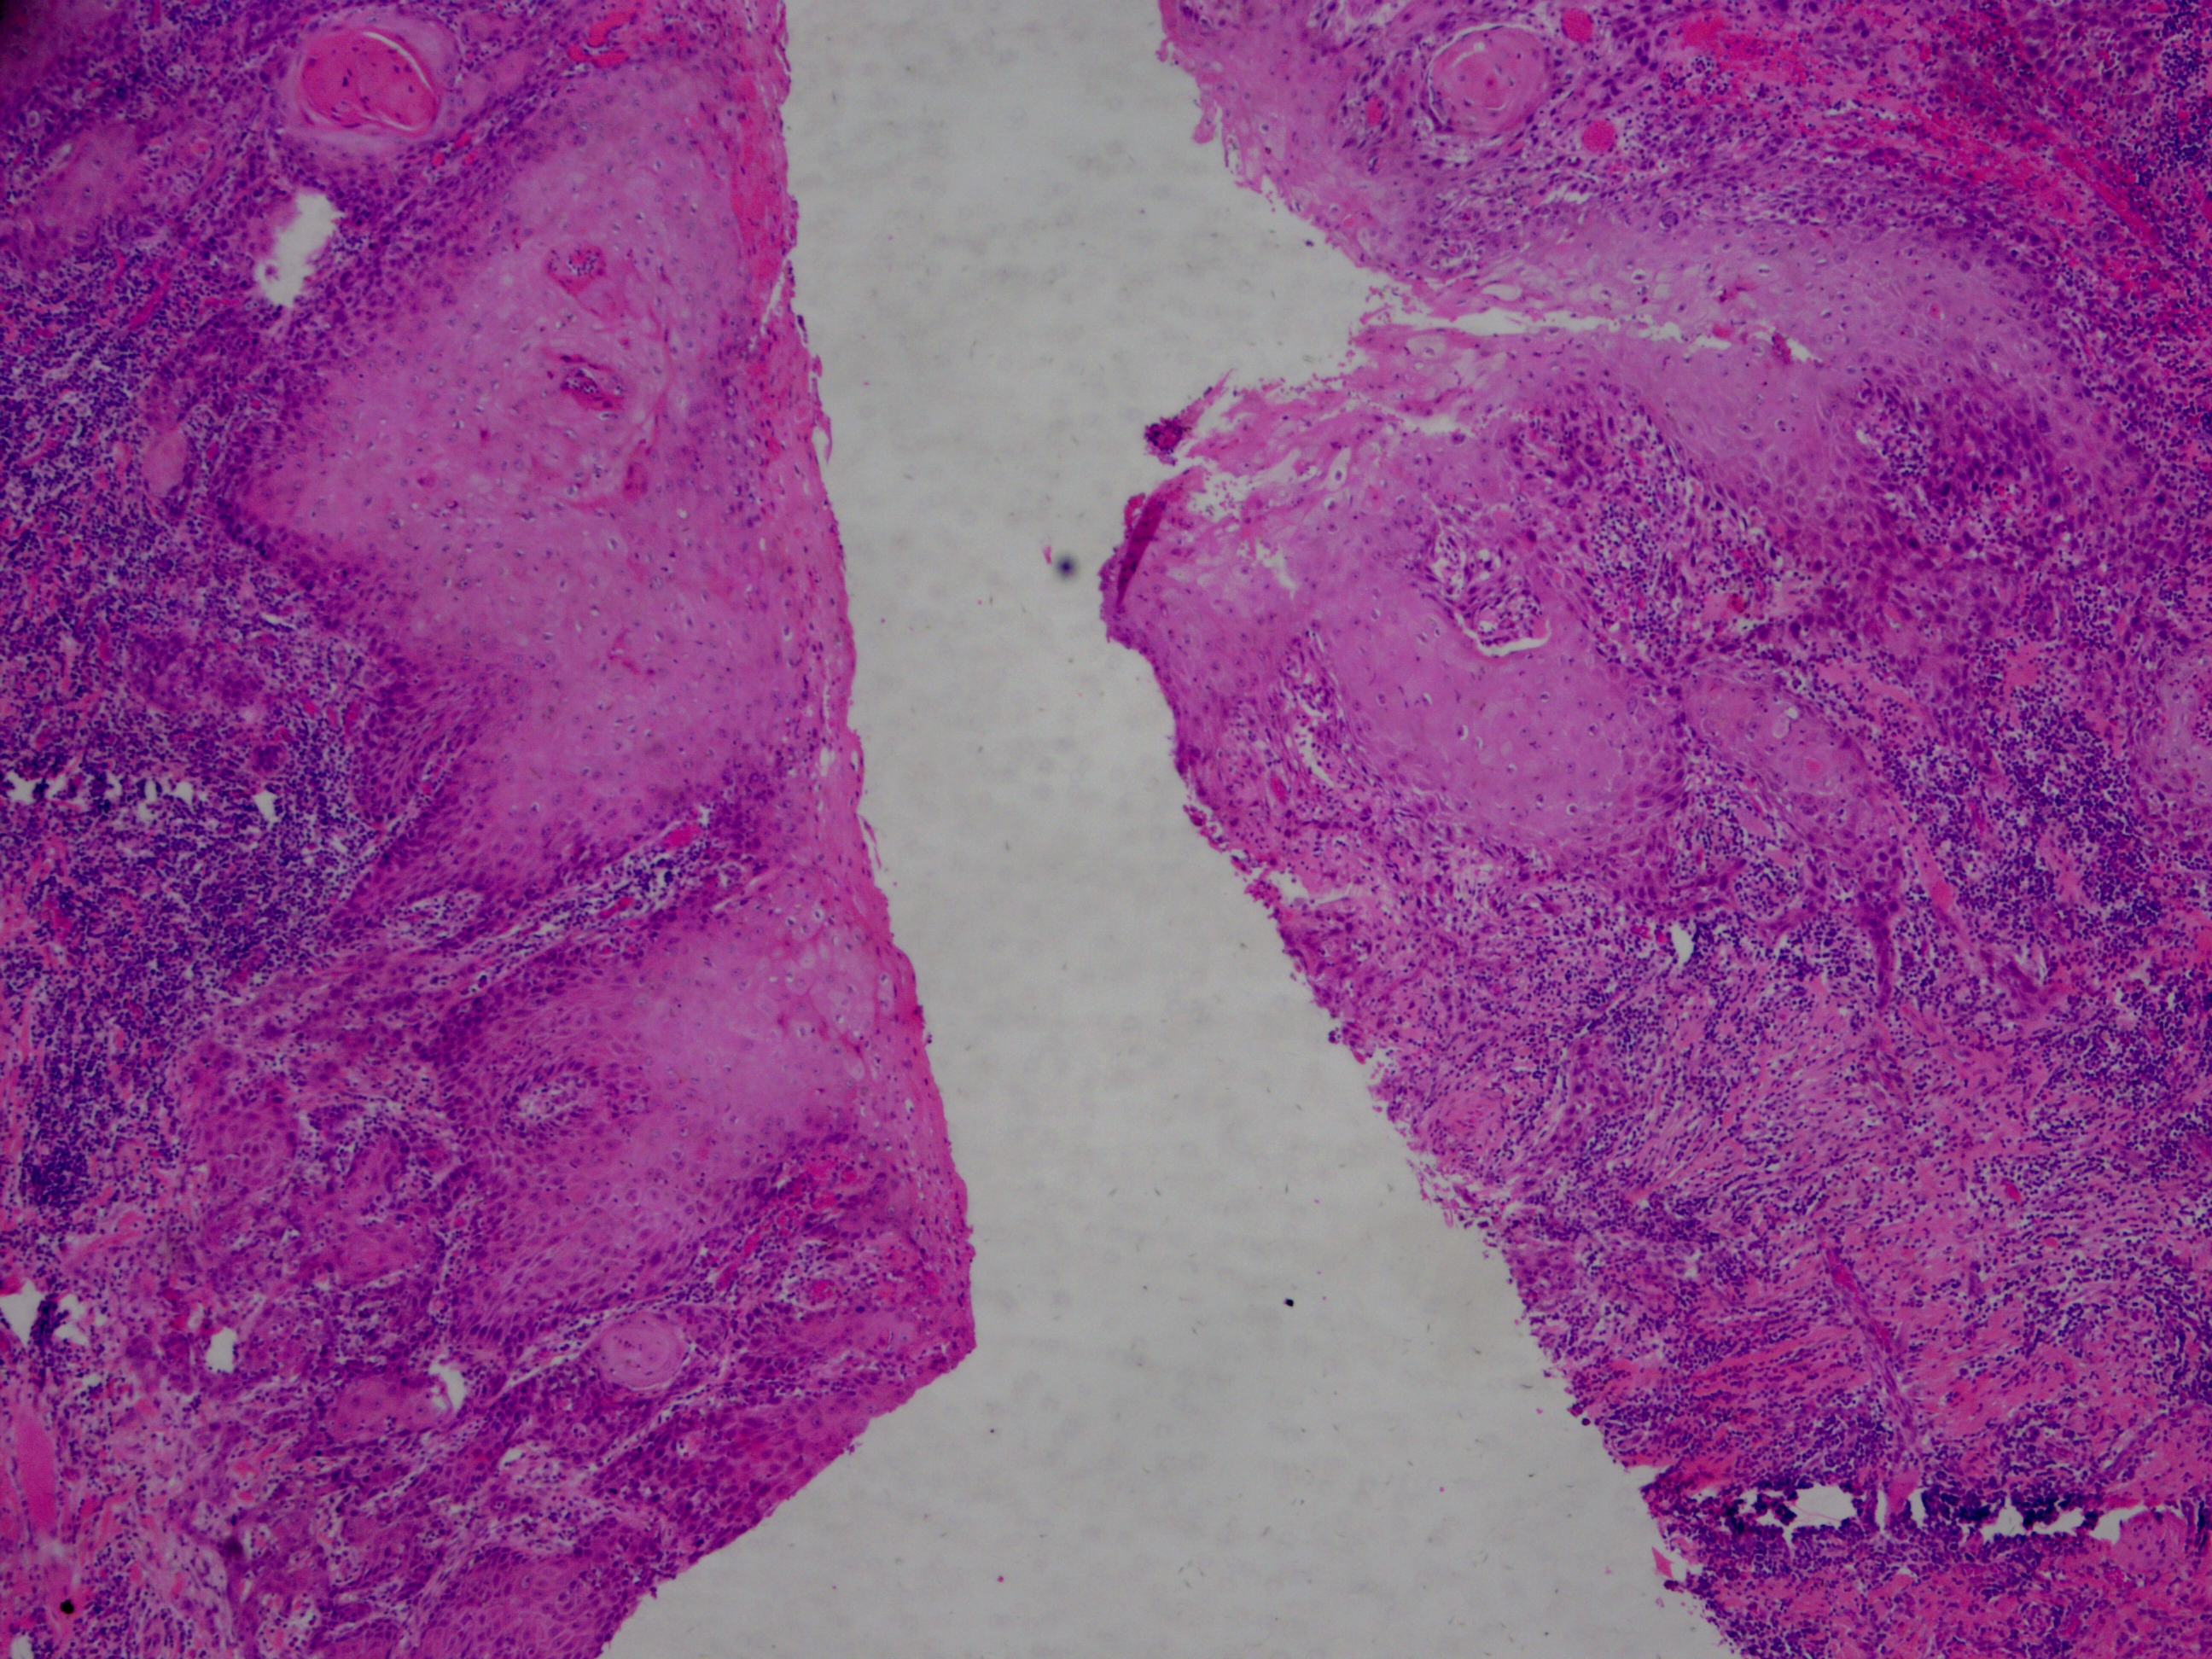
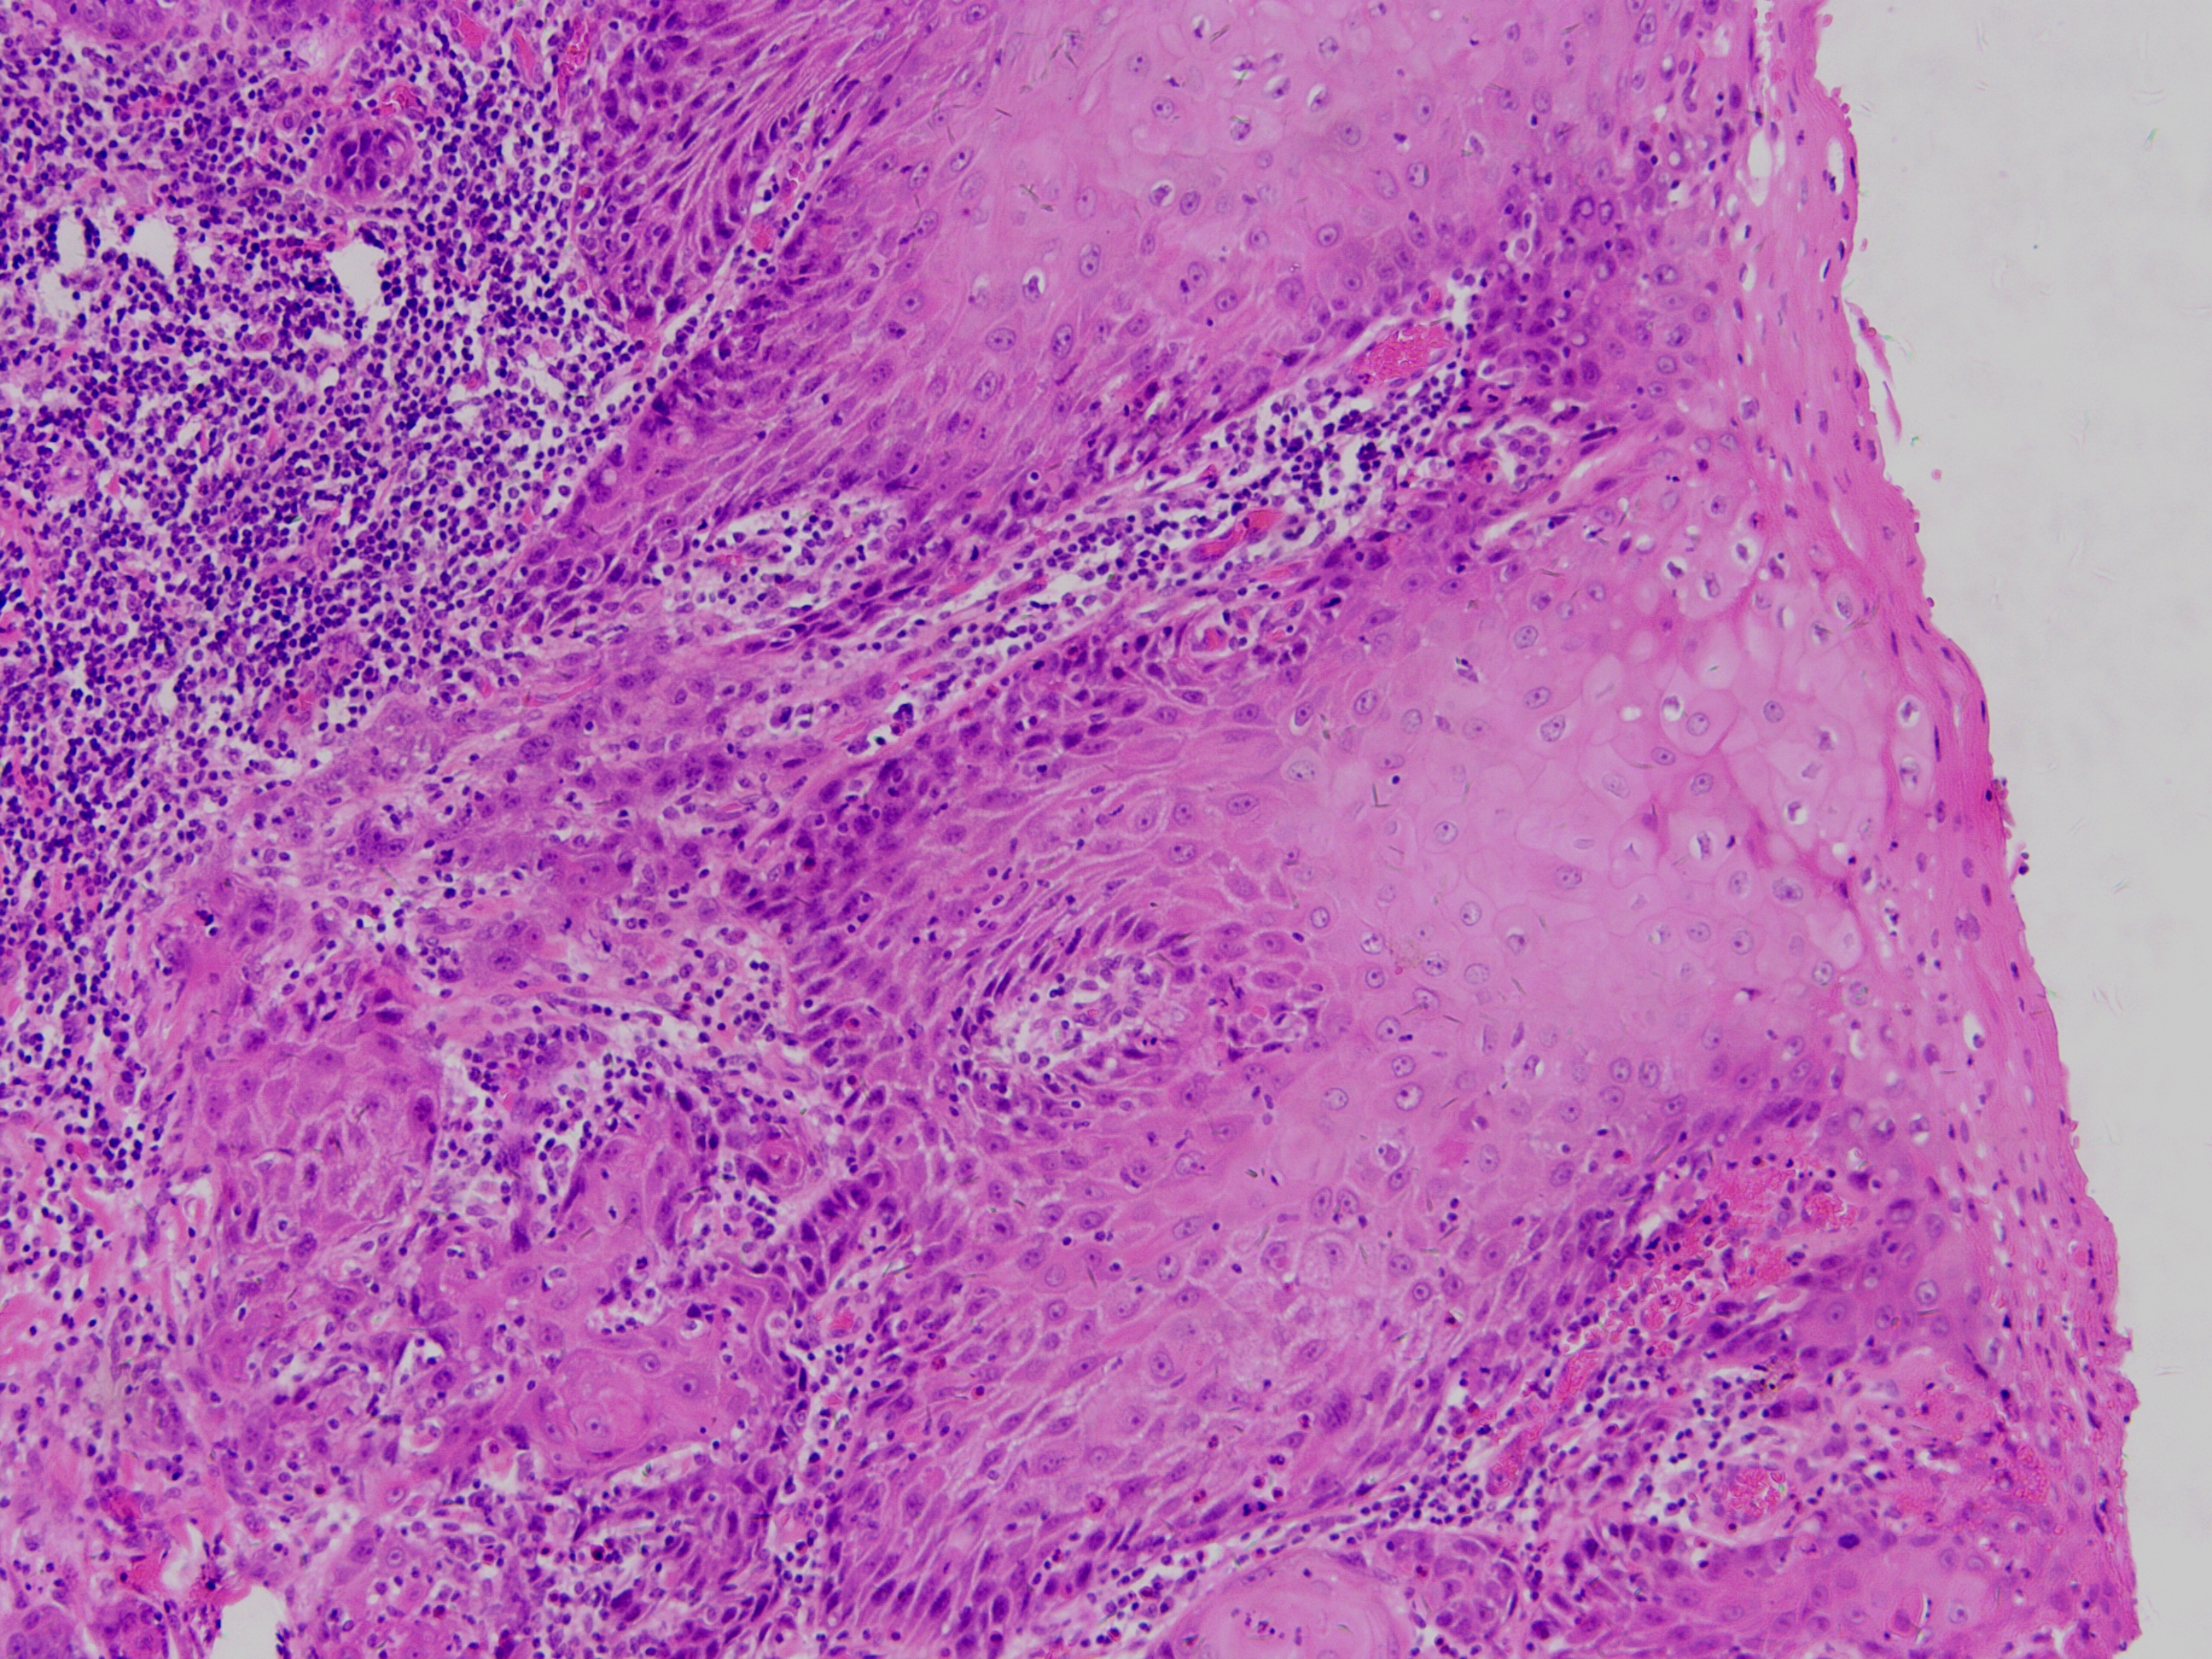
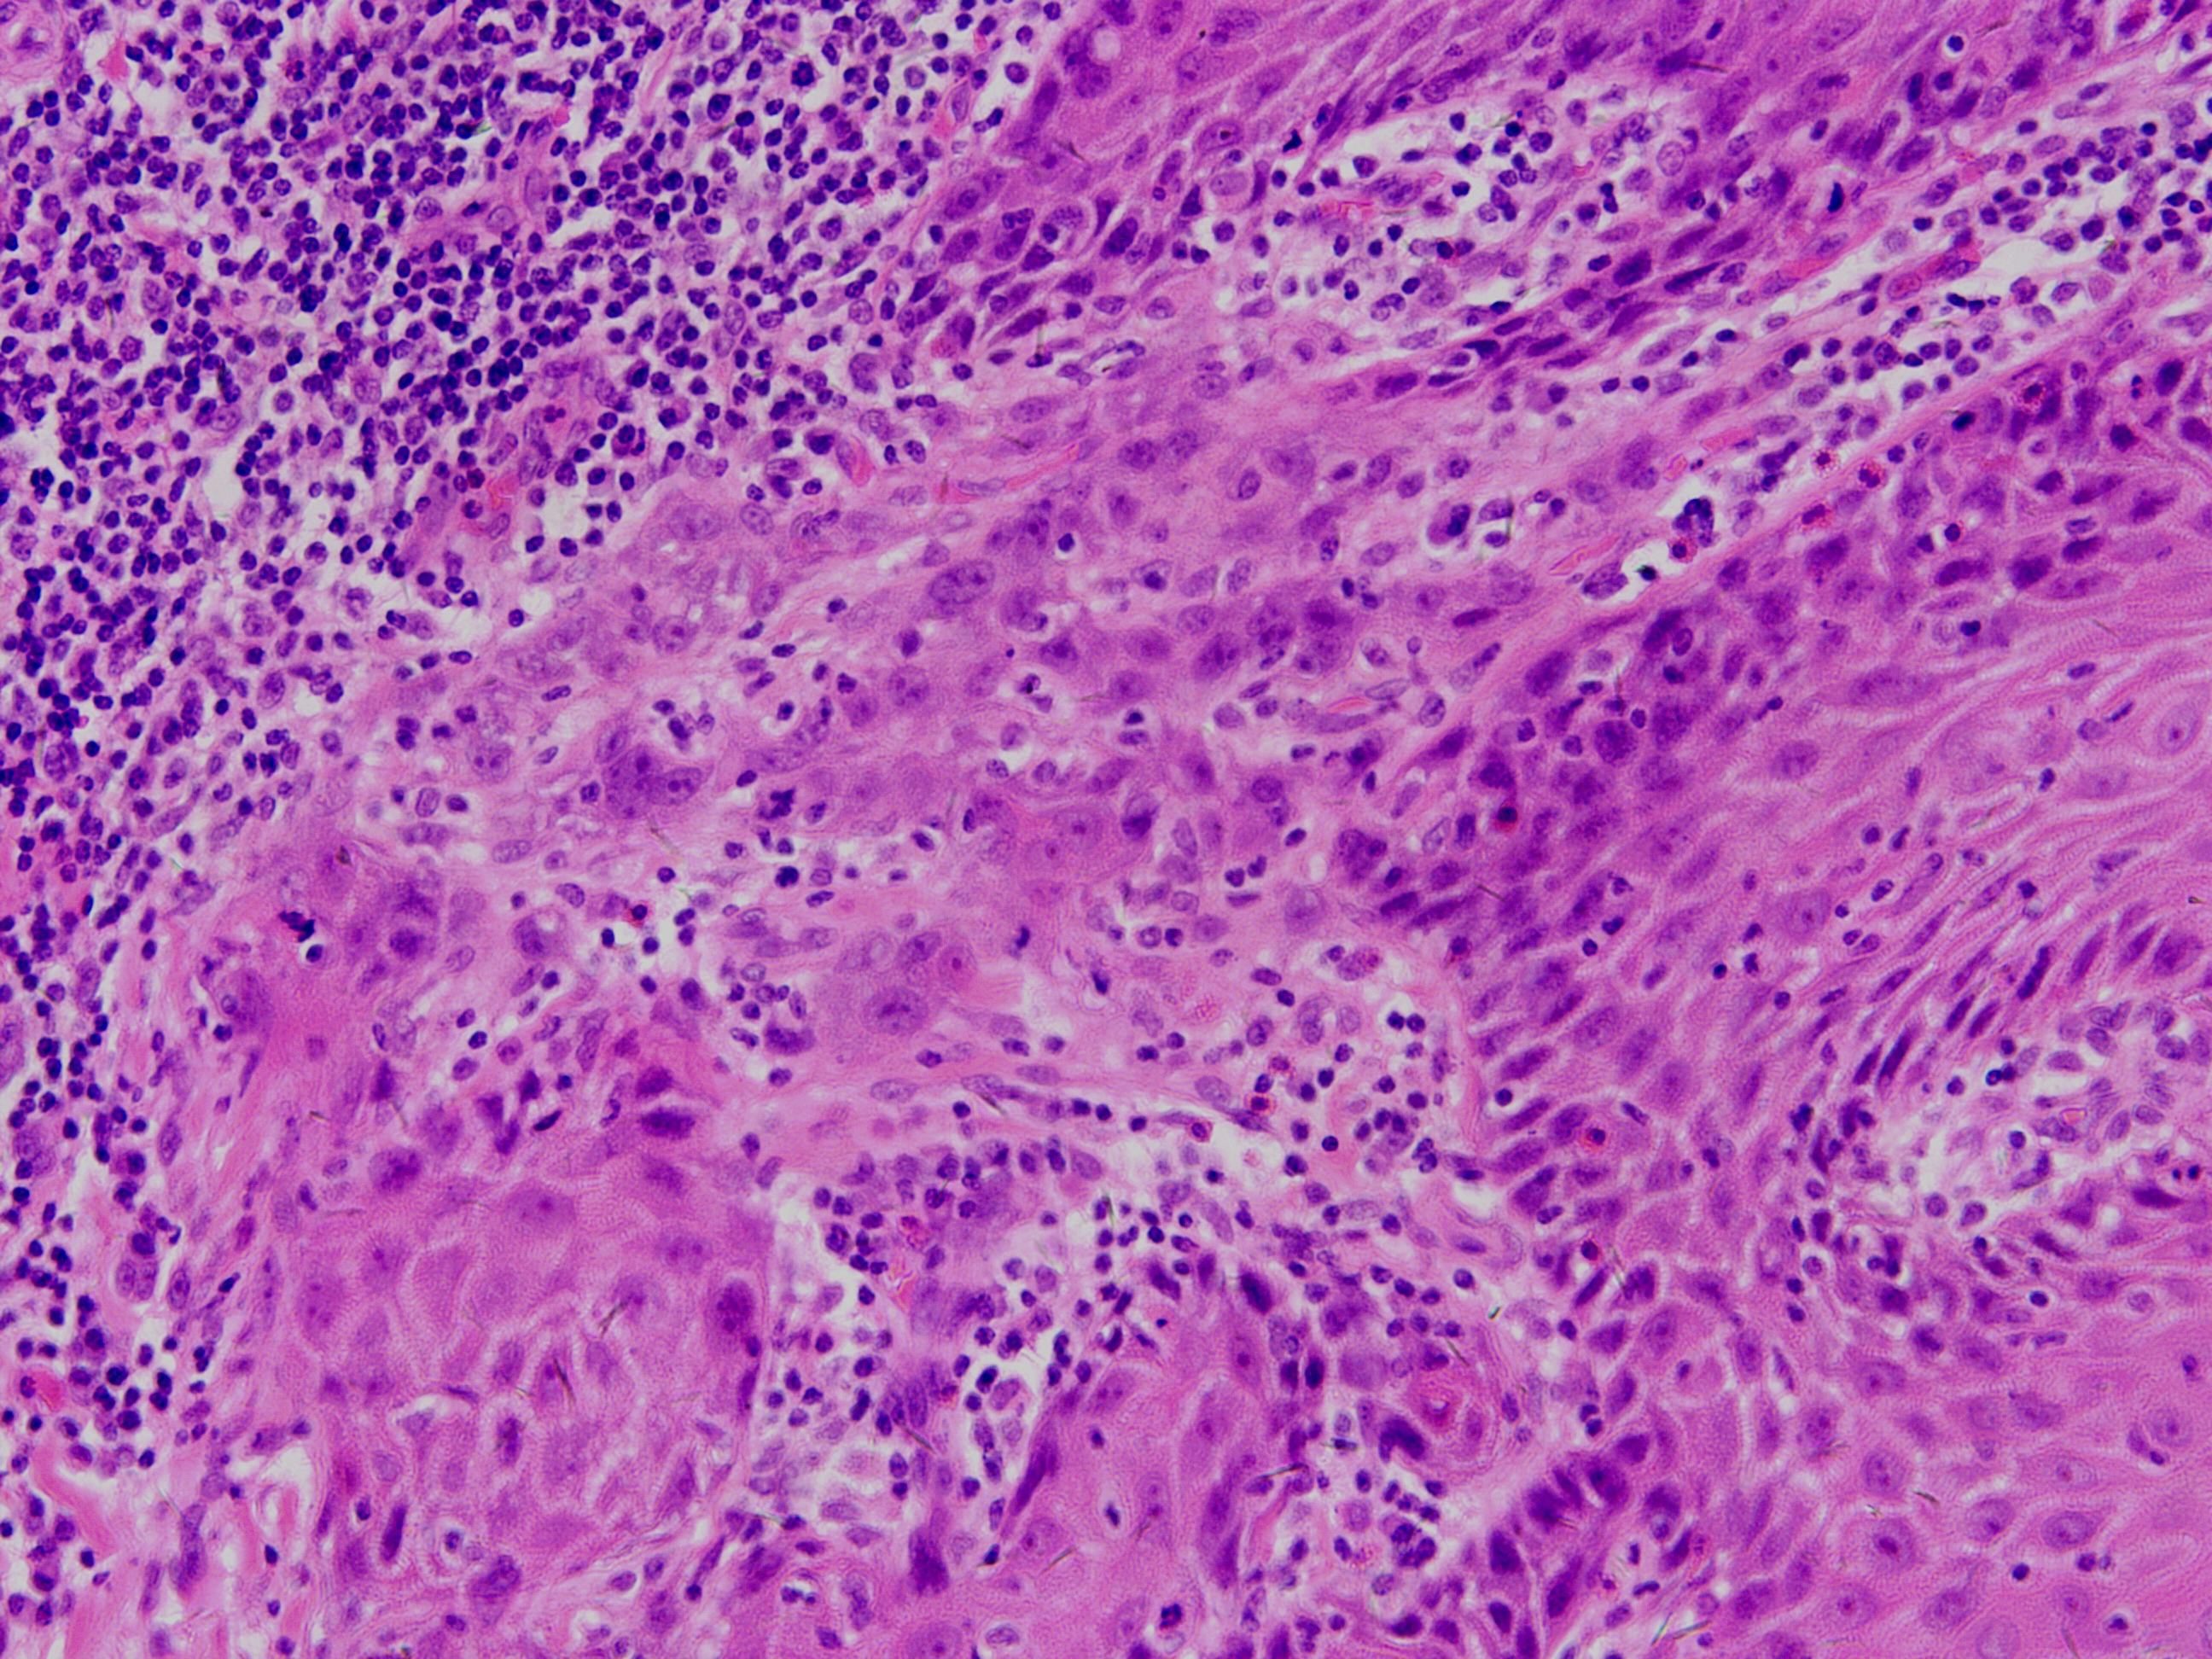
Paraffin section from the gingiva or jaw, H&E: three microscope photos from the lesion at original magnifications of x40, x100 and x200, in that order.
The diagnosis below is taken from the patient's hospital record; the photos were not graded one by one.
Diagnosis: squamous cell carcinoma
Histologic grade: well differentiated